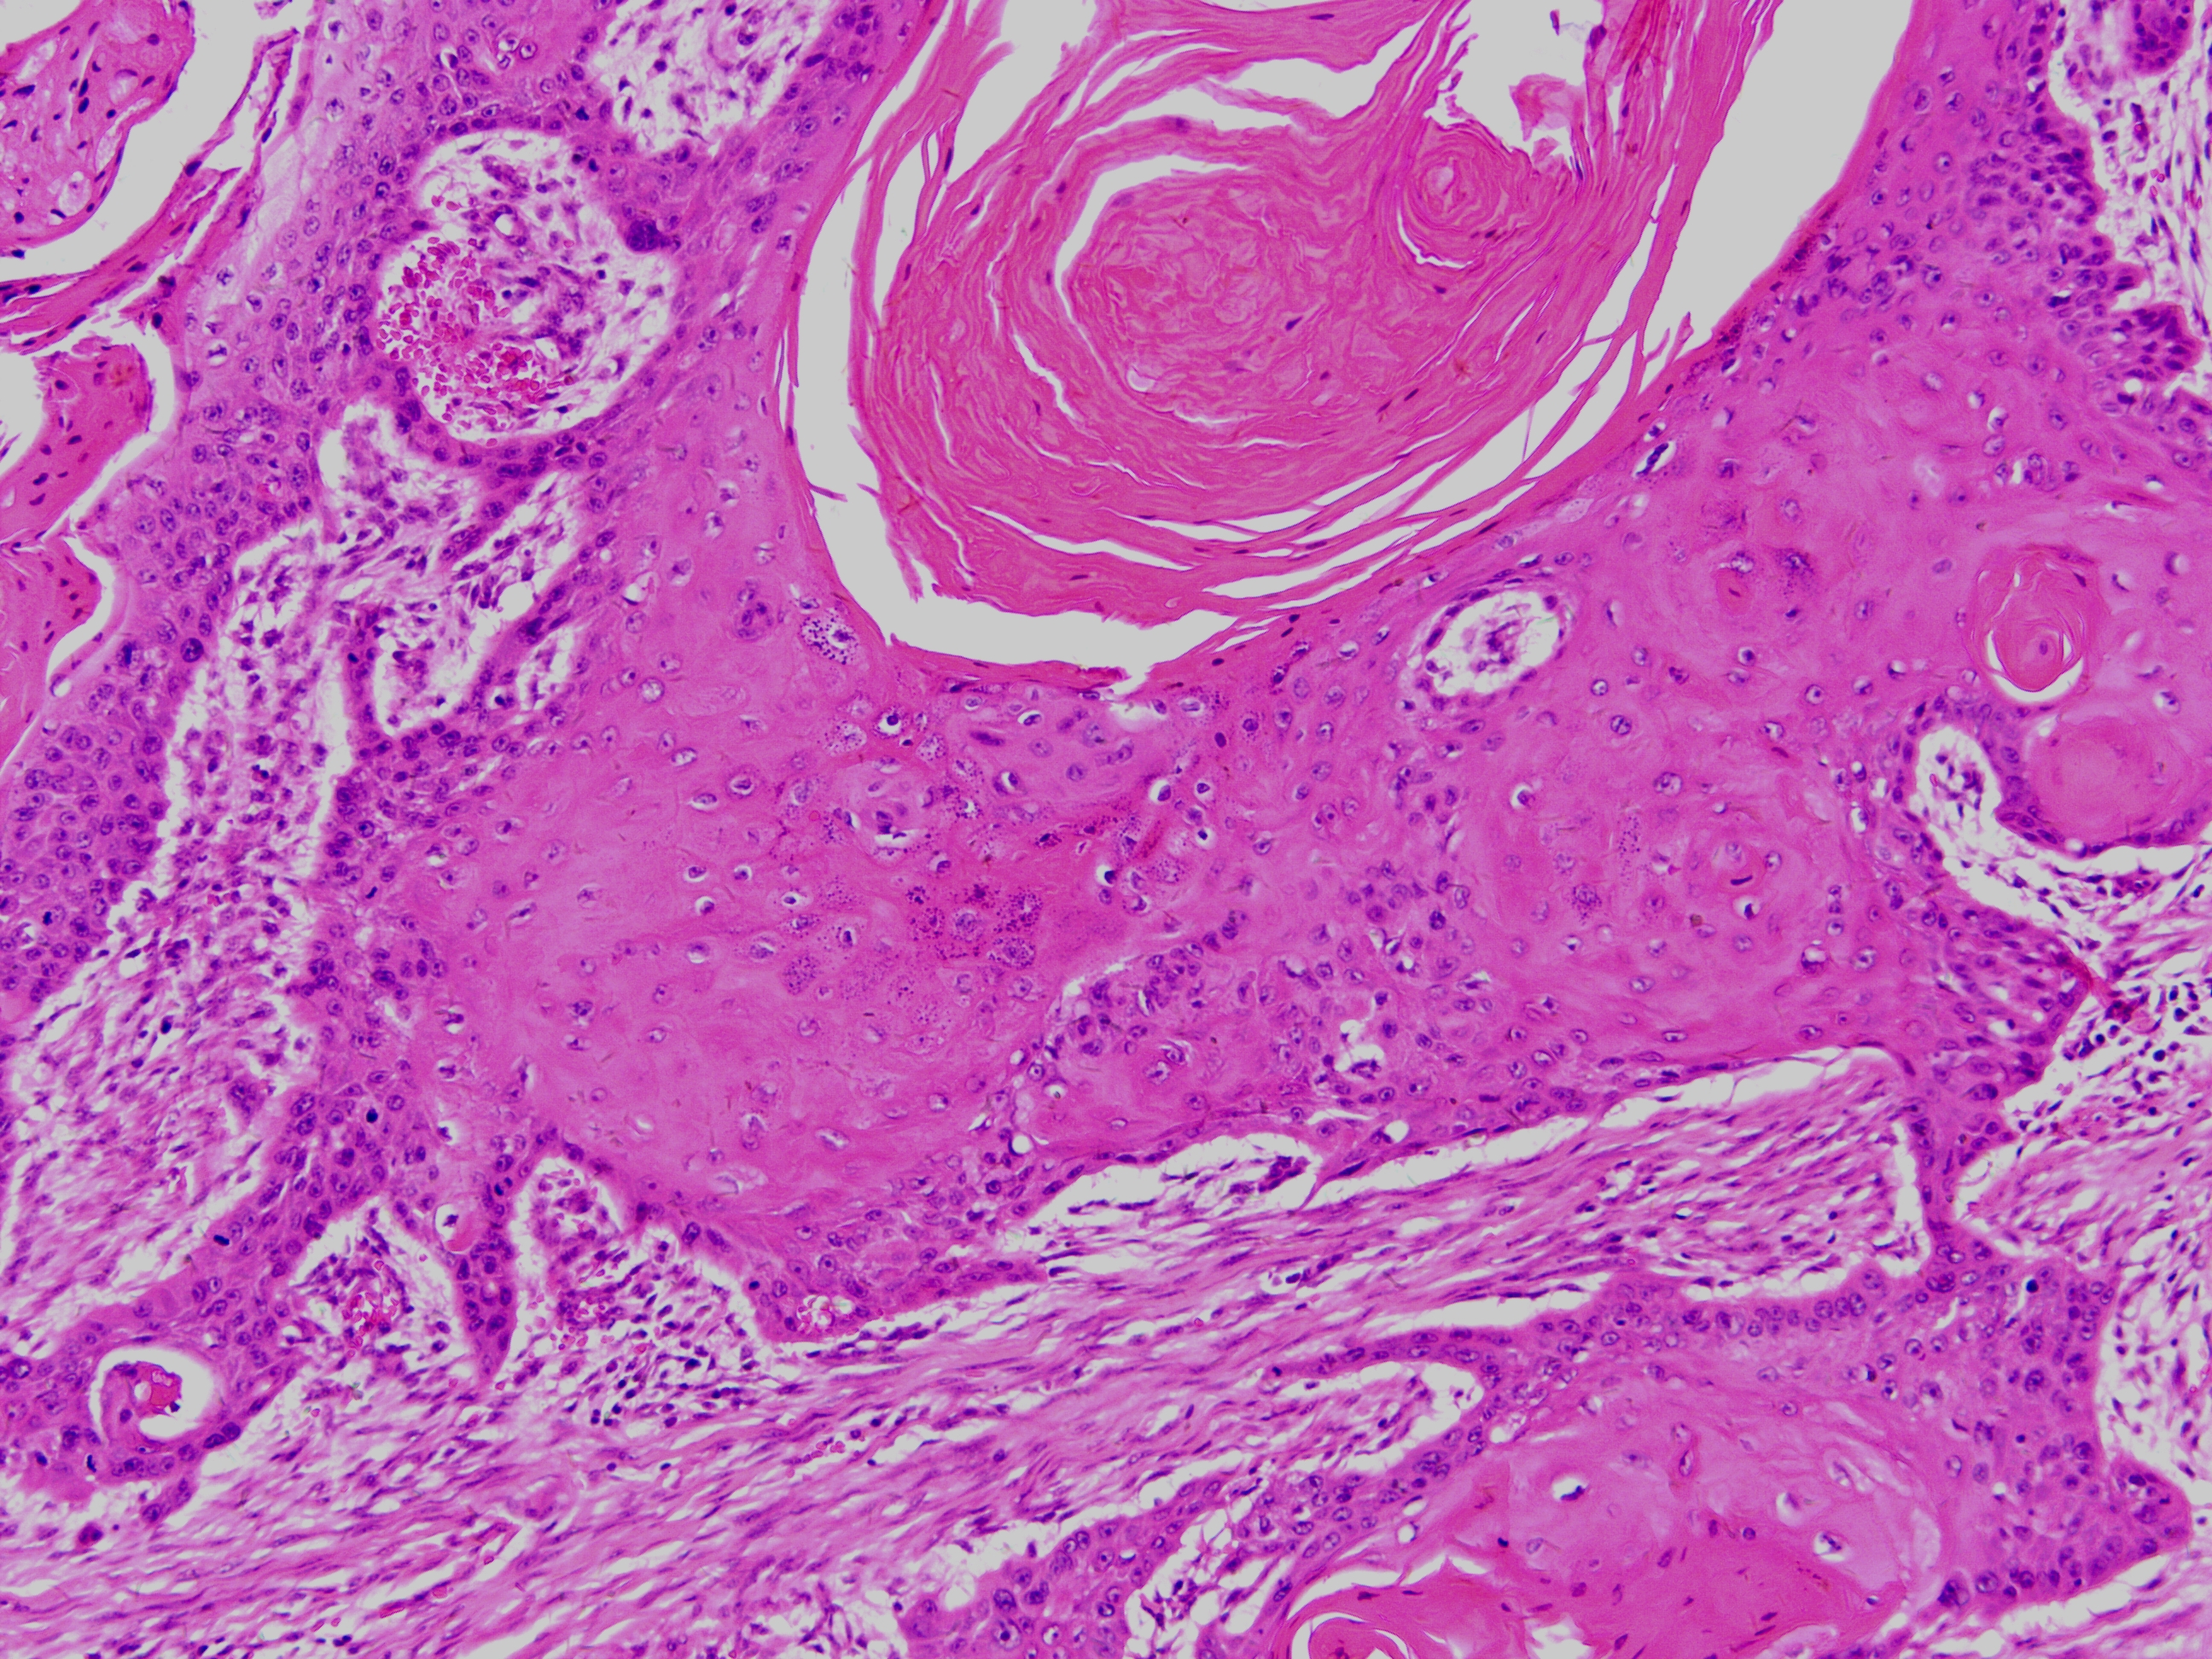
(H&E, ×100)
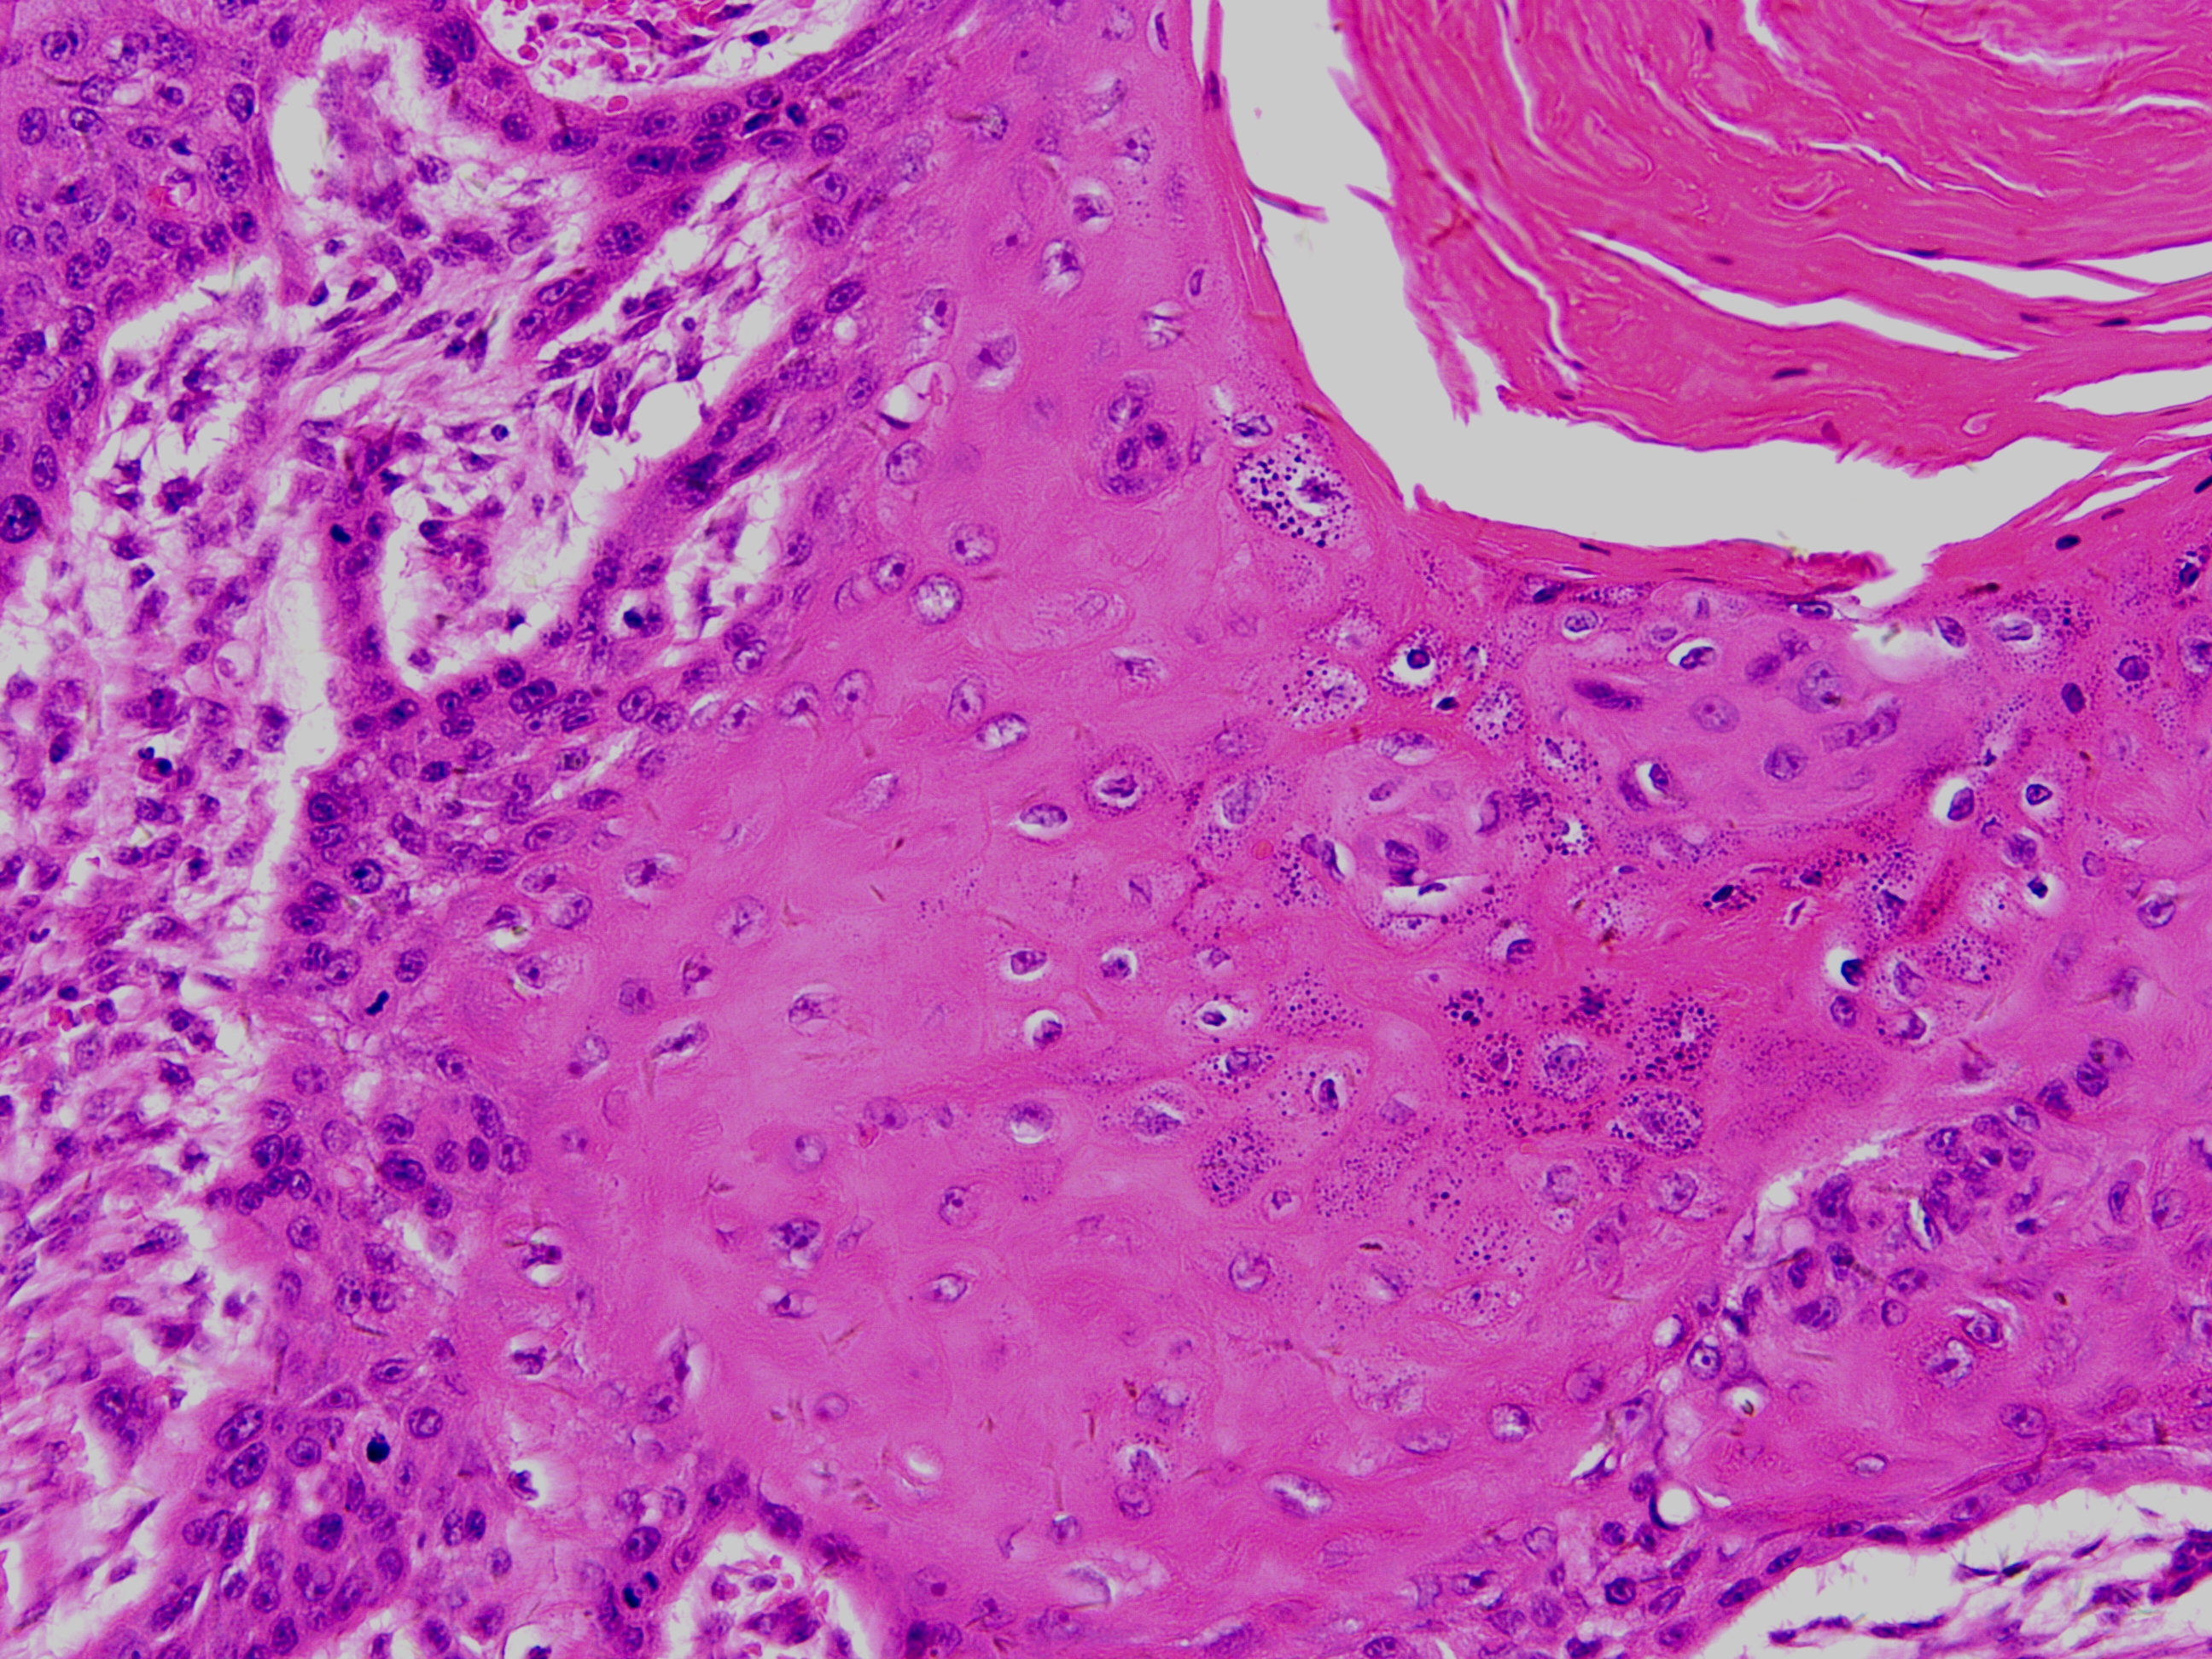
(H&E, ×200)
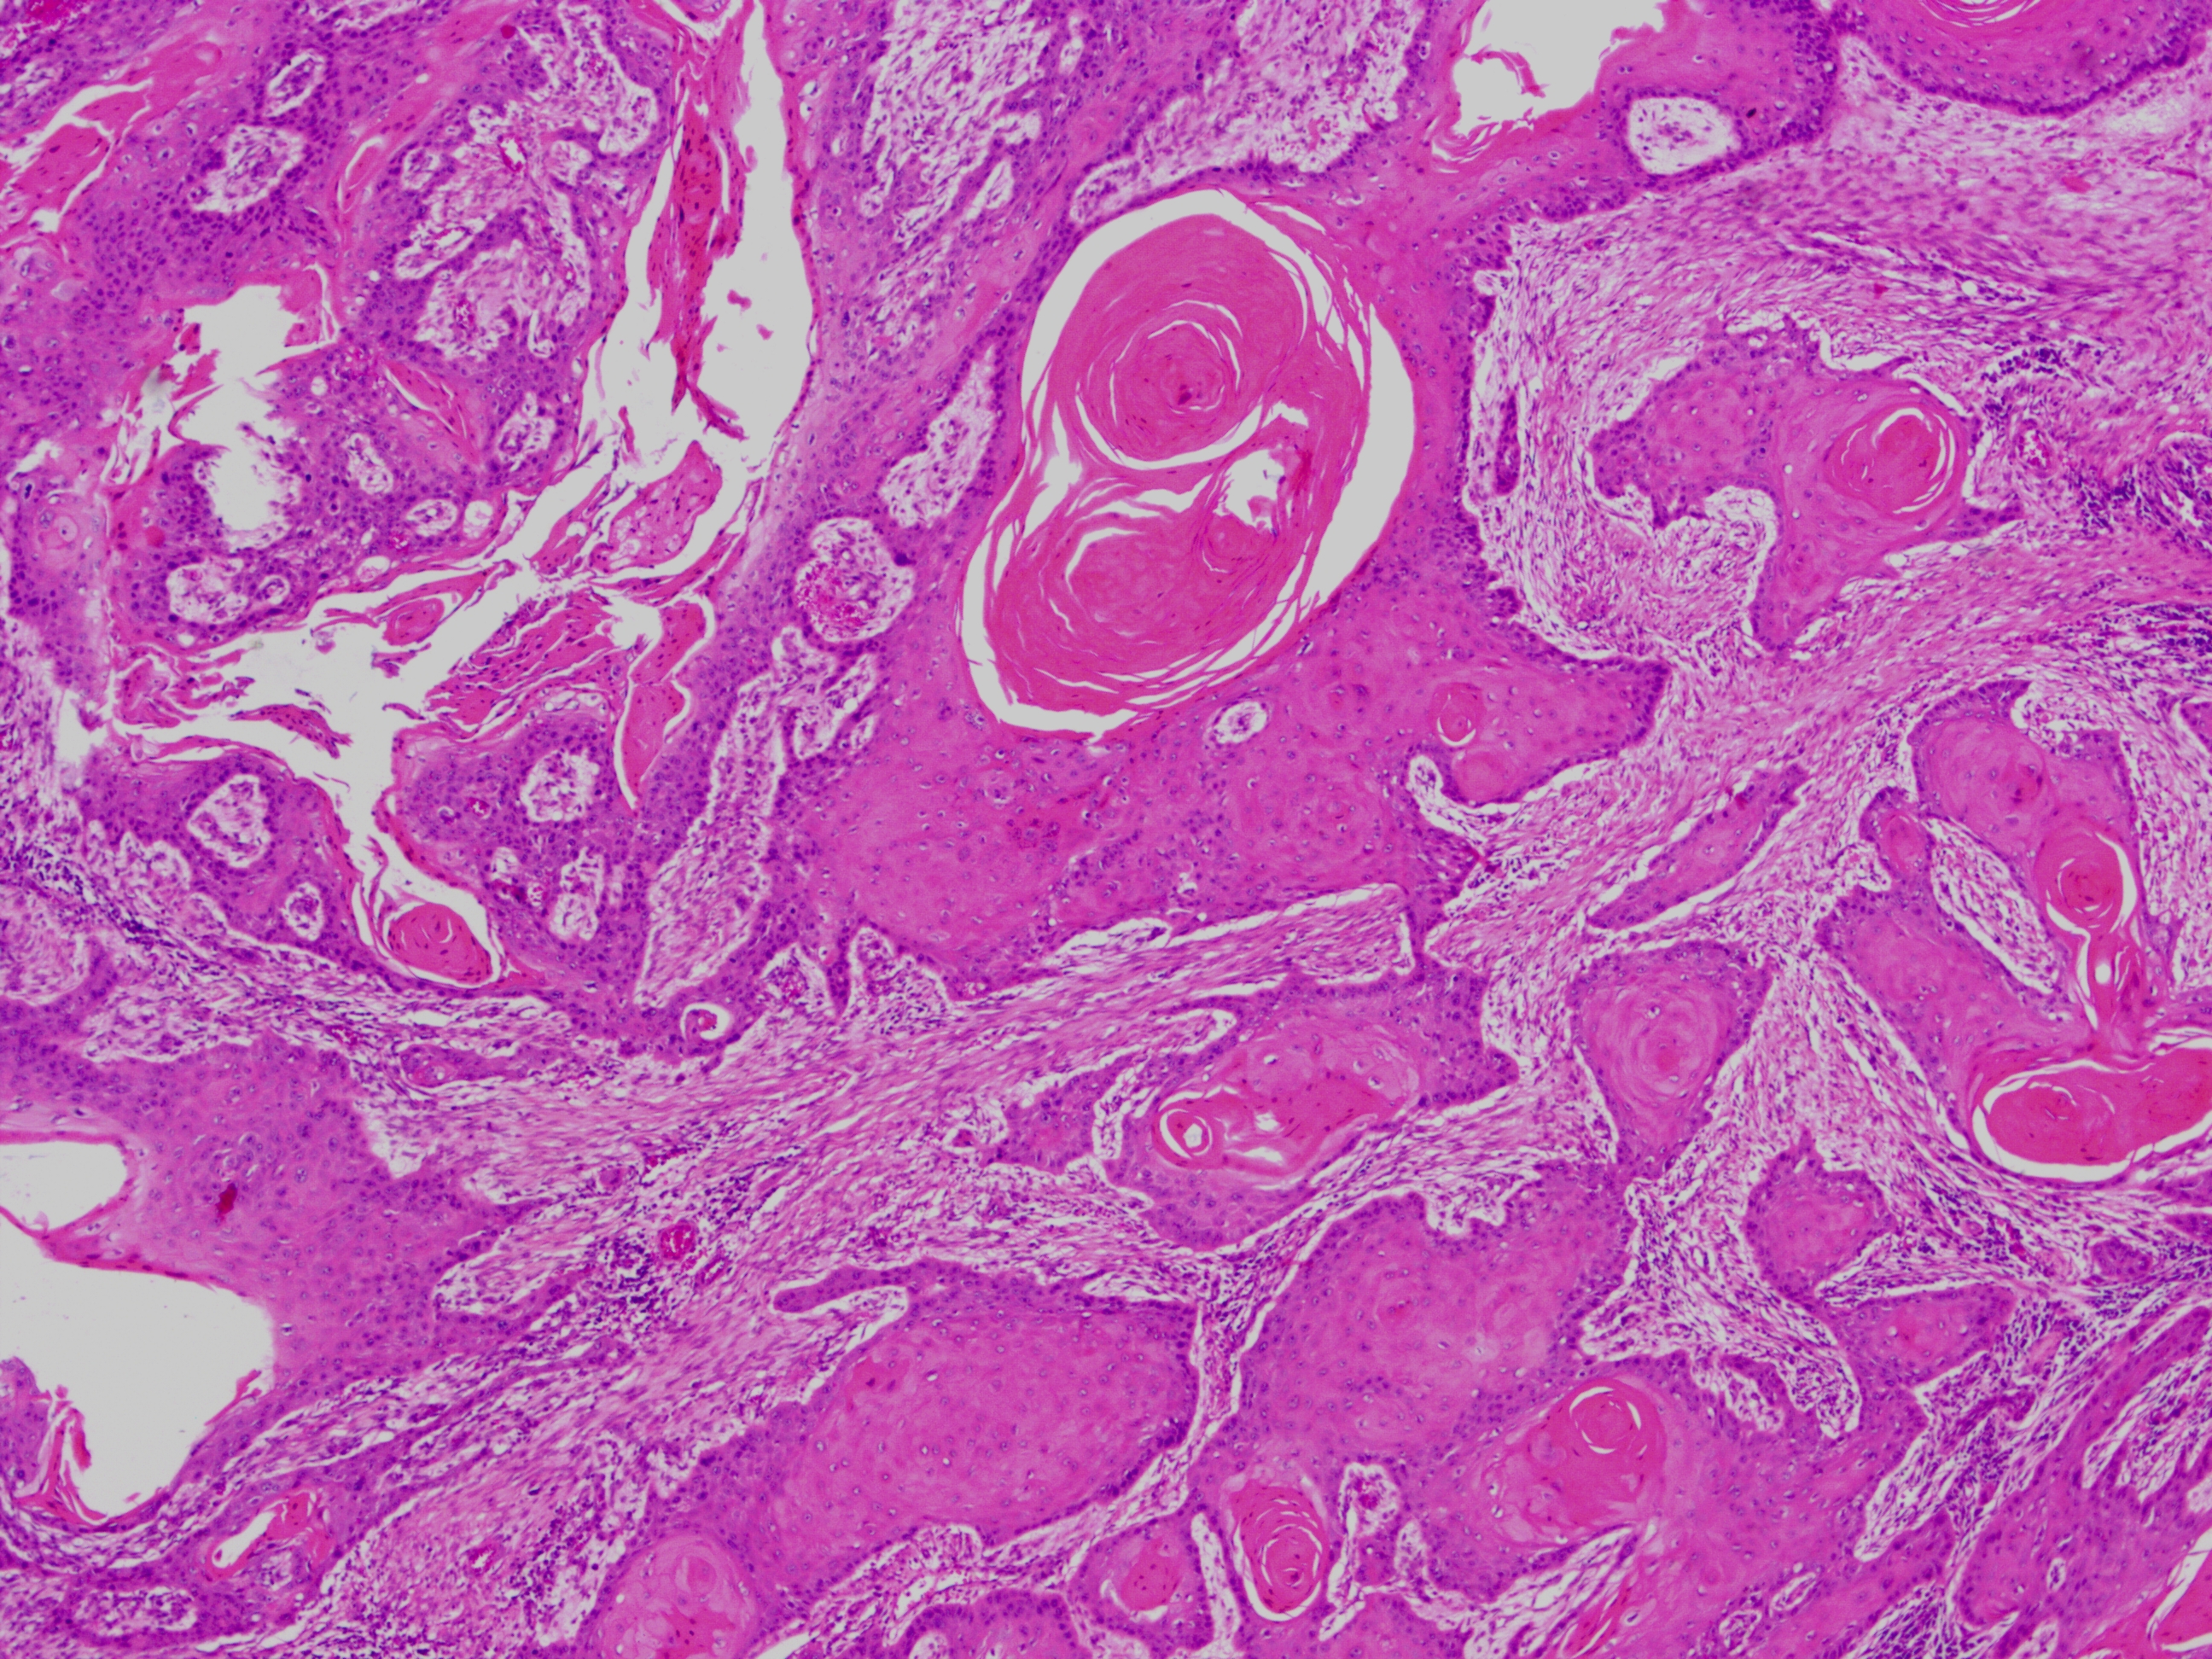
(H&E, ×40)
Hematoxylin and eosin section from the tongue, with the tumor core photographed through the microscope.
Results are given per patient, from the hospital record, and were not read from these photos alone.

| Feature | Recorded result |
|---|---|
| Diagnosis | oral squamous cell carcinoma |
| Differentiation | moderately differentiated |
| Perineural invasion | present |
| Intravascular tumor emboli | not recorded |
| Regional lymph node metastasis | not recorded |
| Resection margin | clear of tumor |